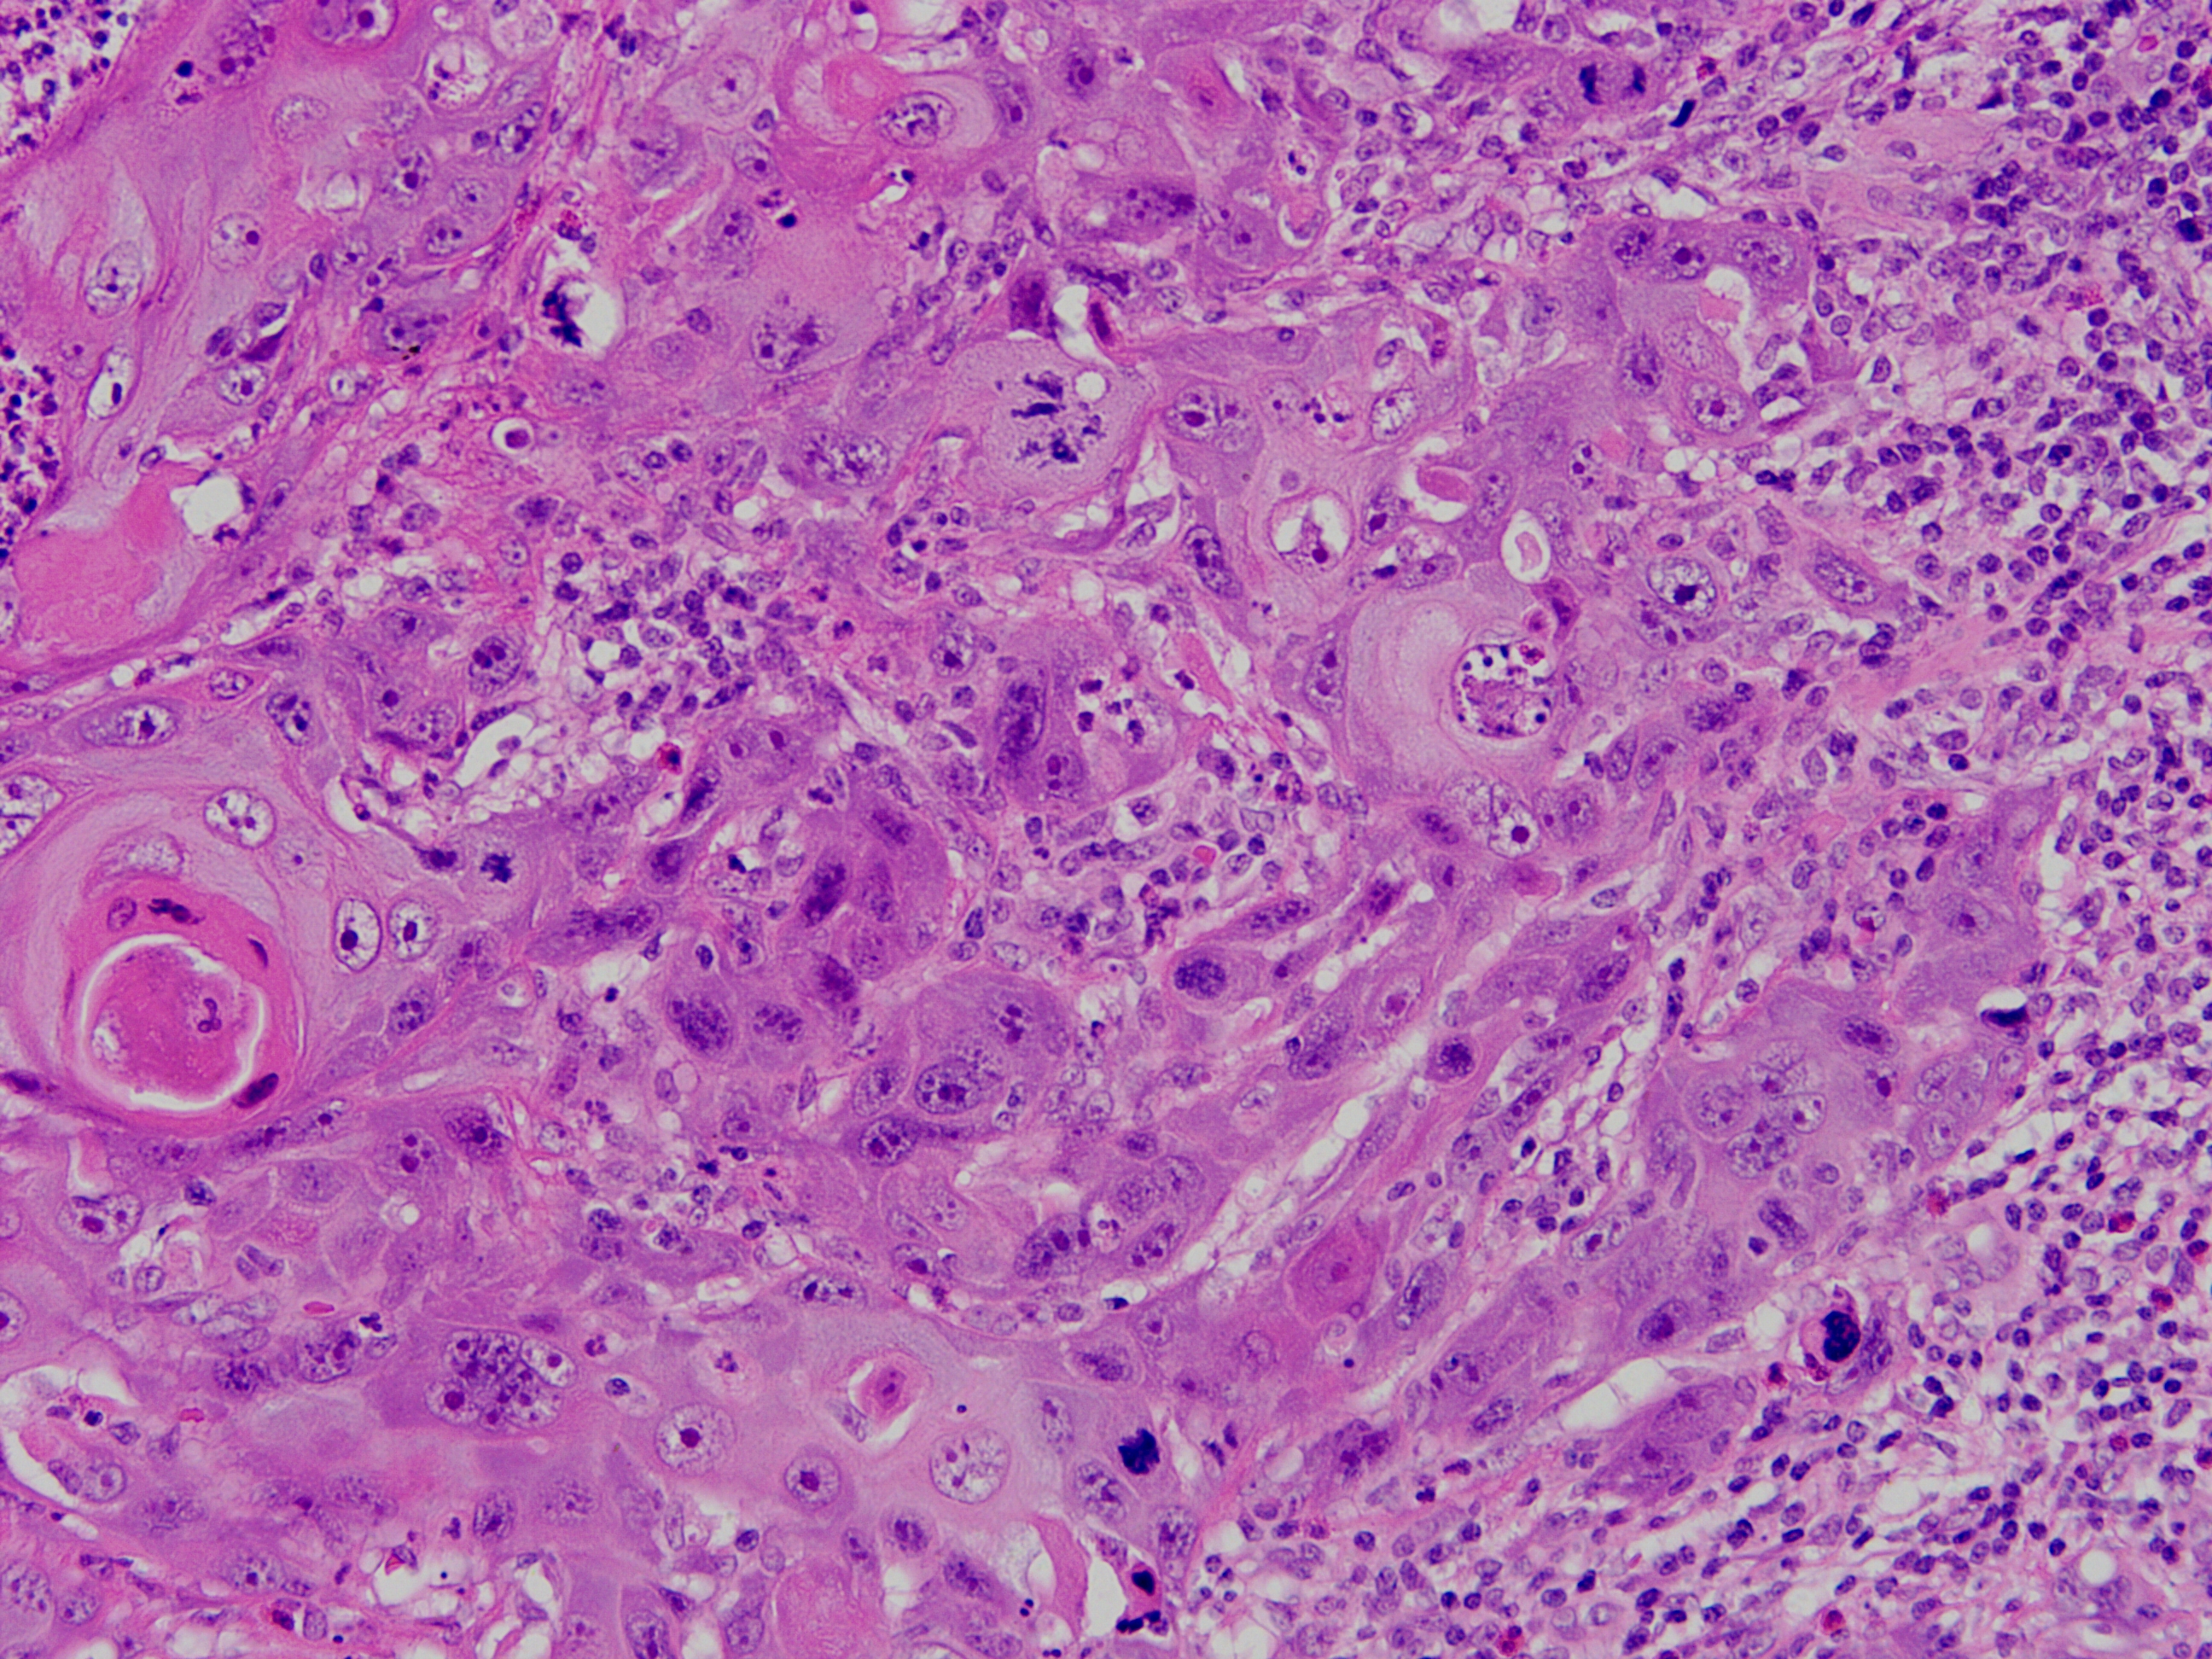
(H&E, original magnification ×200)
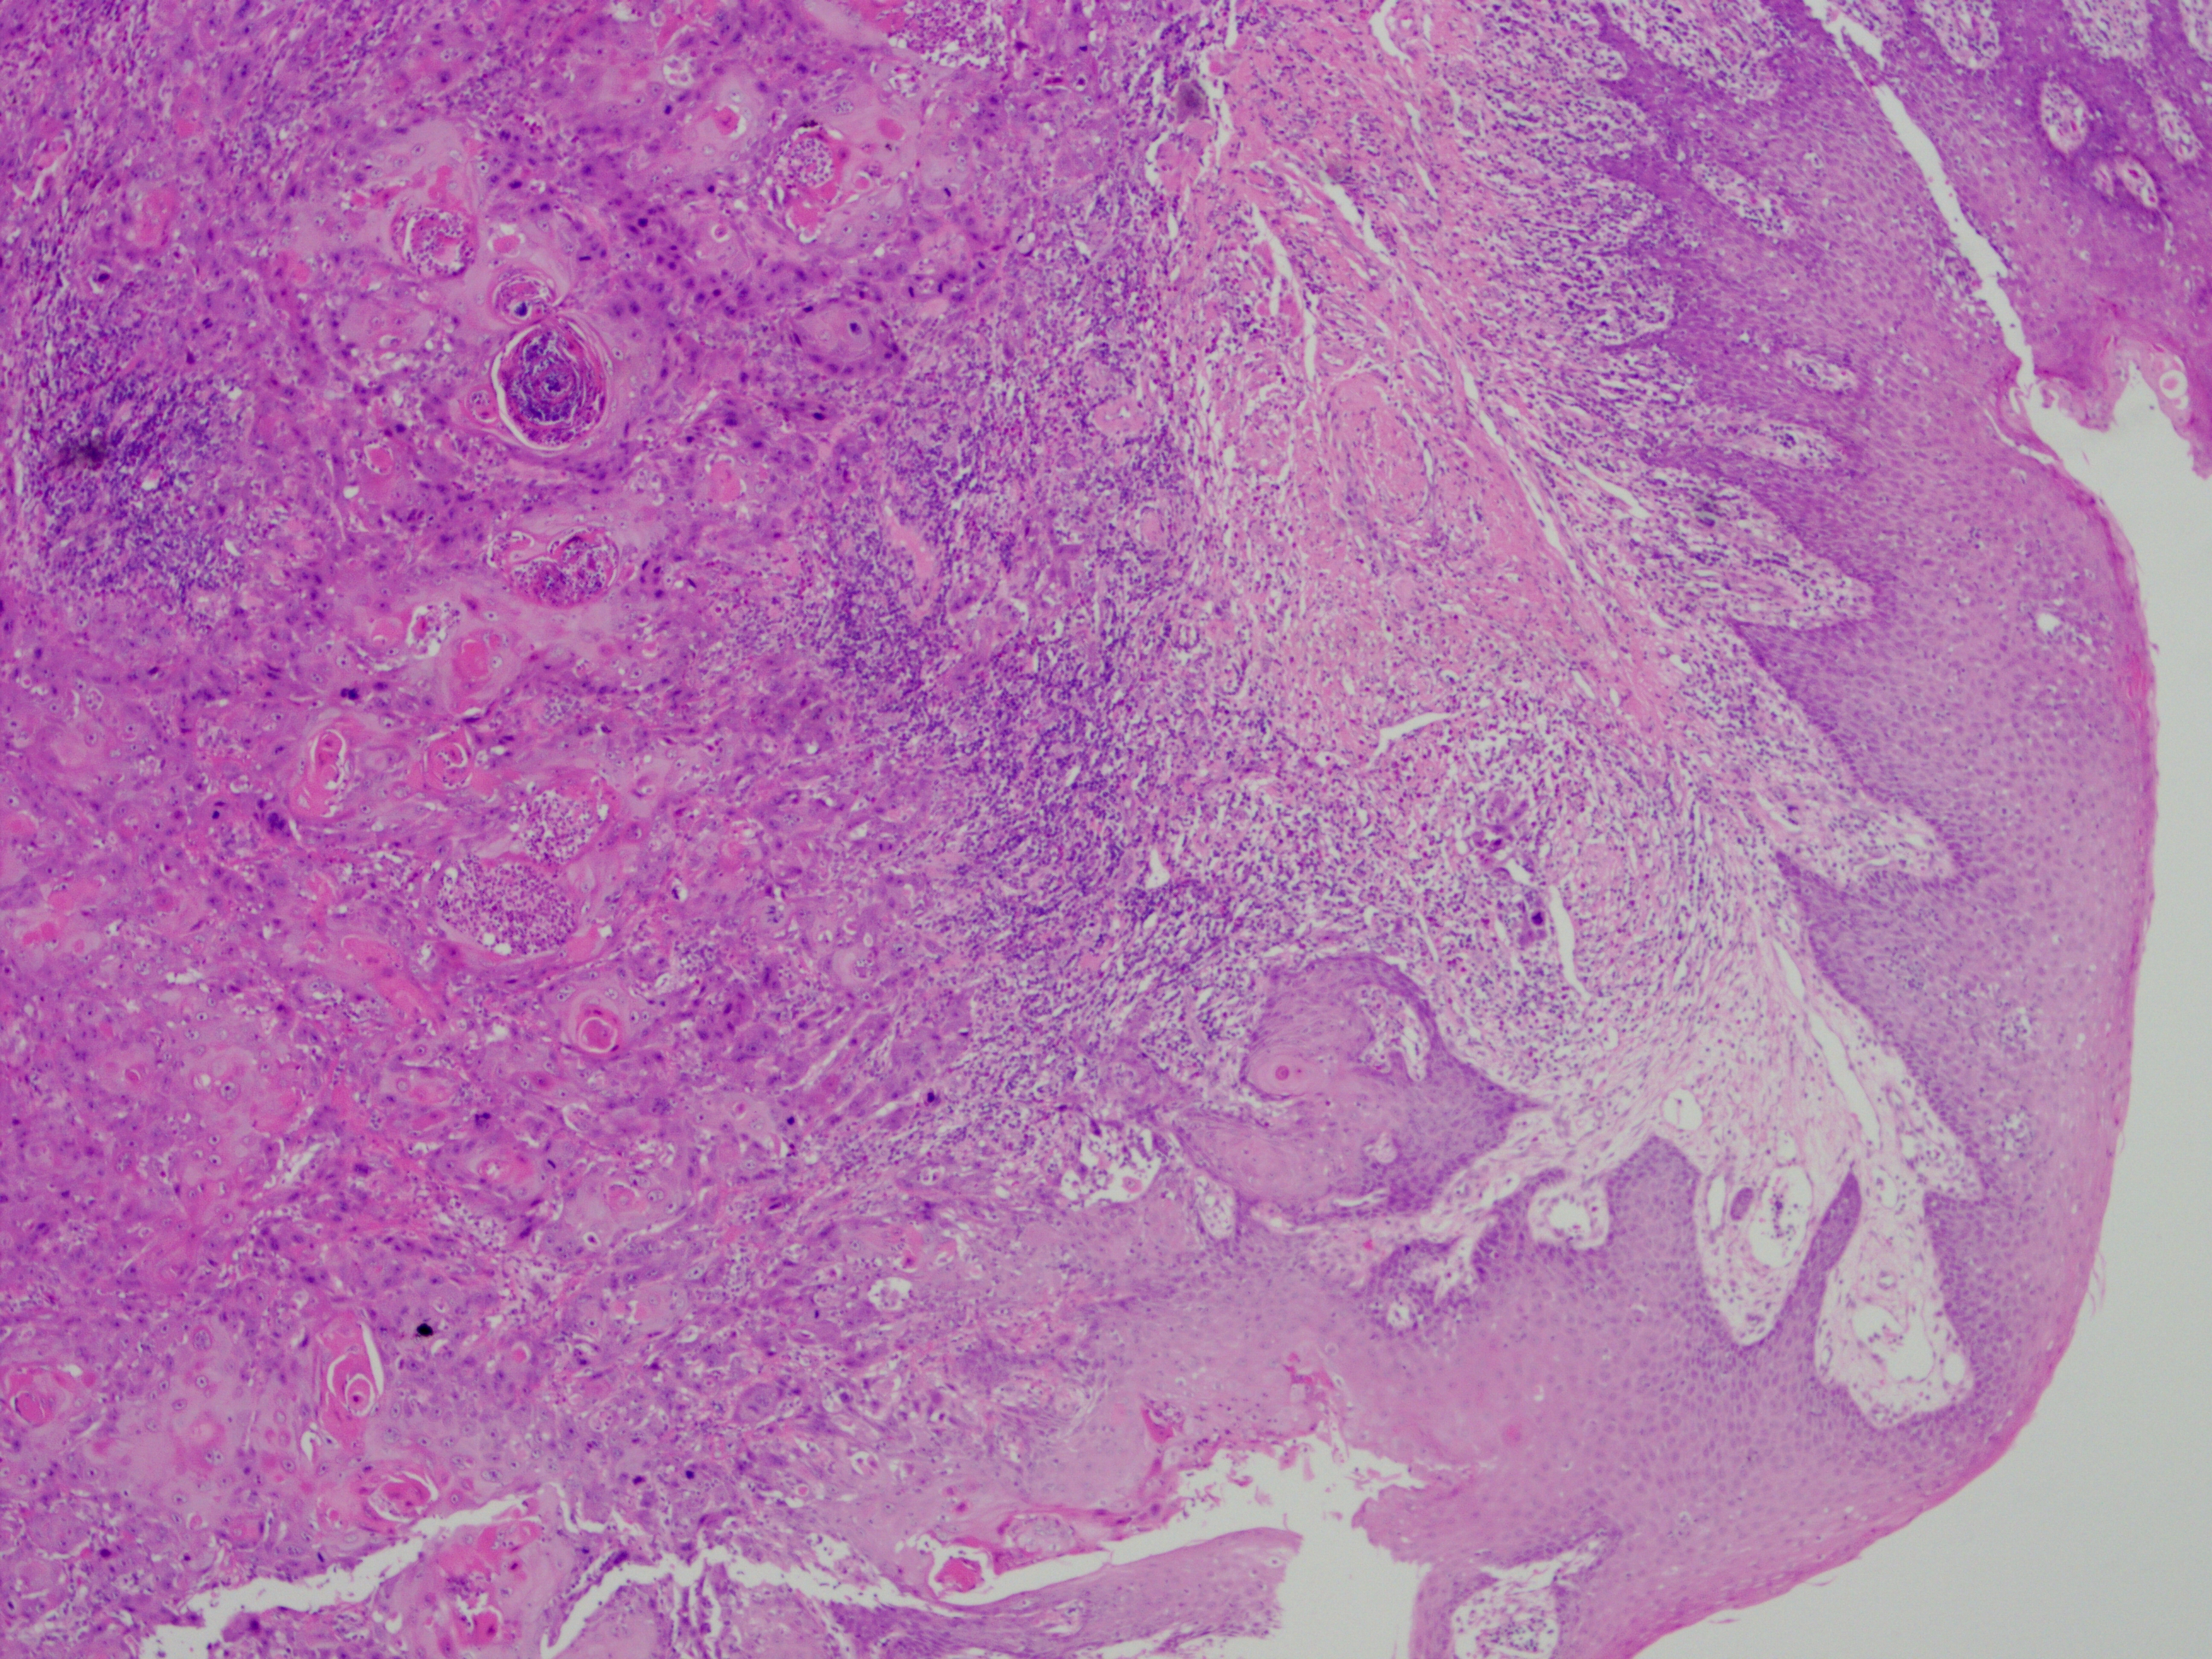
(H&E, original magnification ×40)
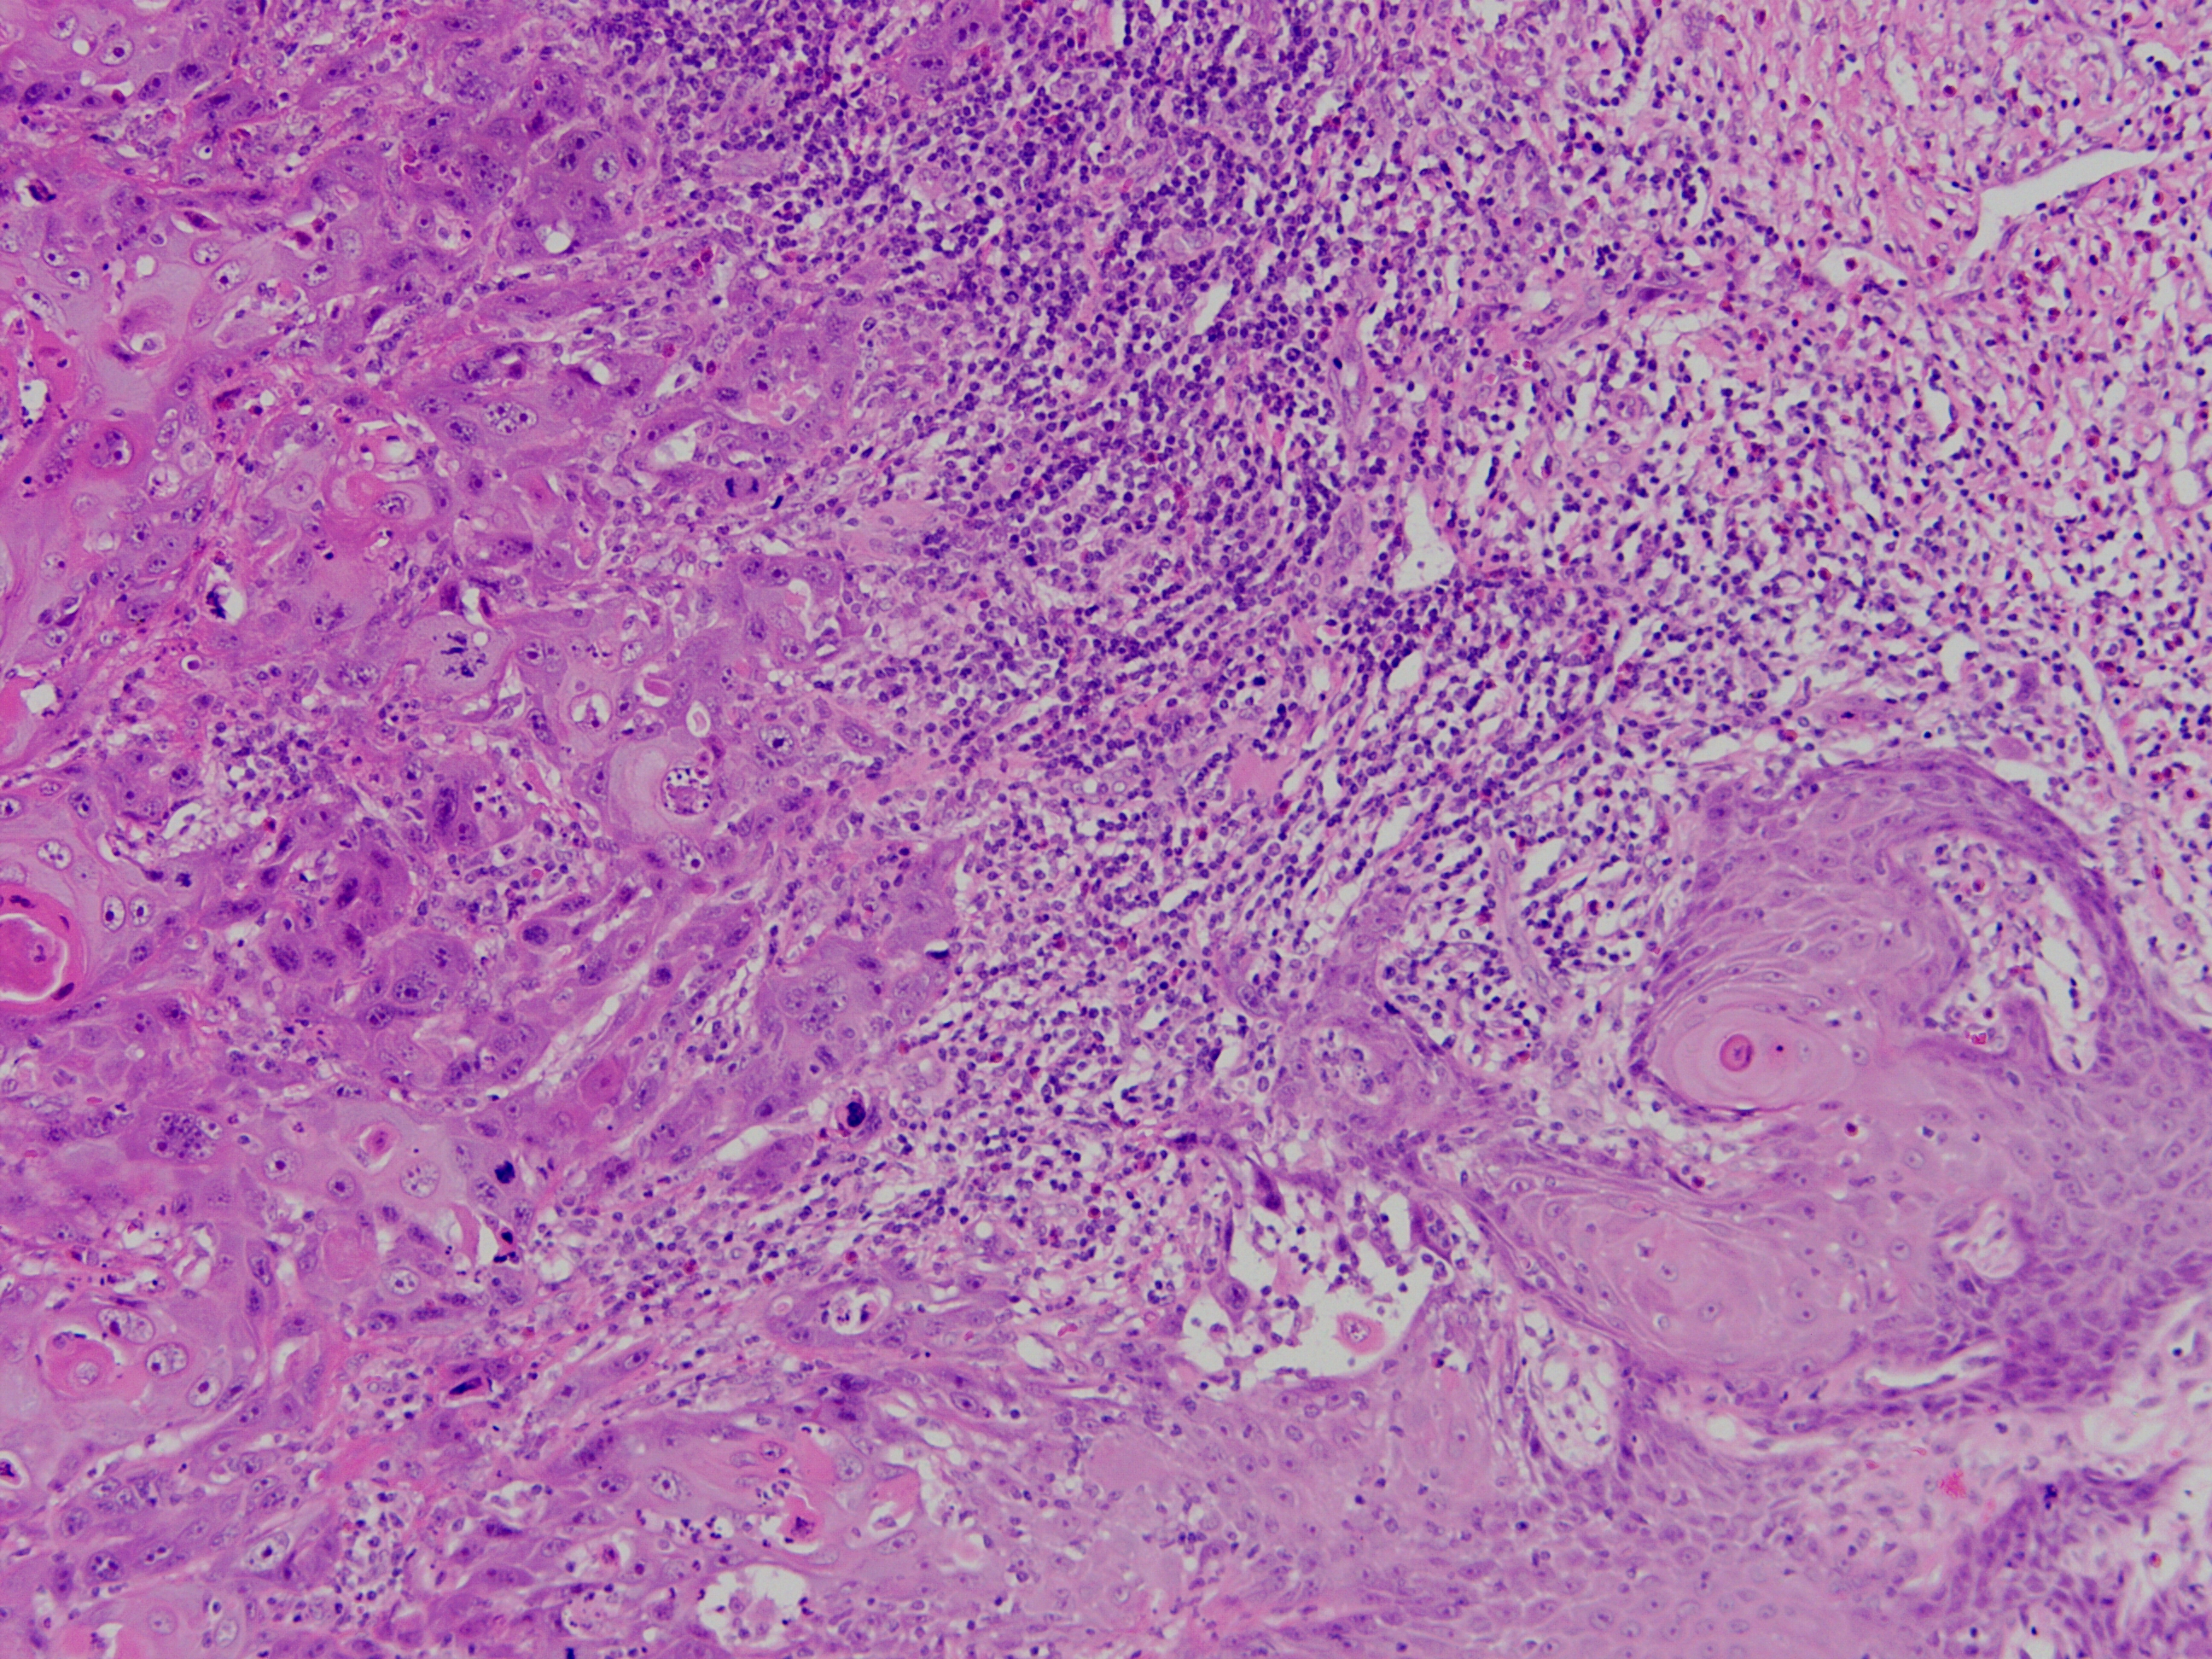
(H&E, original magnification ×100)
Paraffin section from the floor of the mouth, H&E: three microscope photos from the lesion.
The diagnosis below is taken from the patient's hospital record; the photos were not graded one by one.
Diagnosis: oral squamous cell carcinoma
Differentiation: moderately differentiated